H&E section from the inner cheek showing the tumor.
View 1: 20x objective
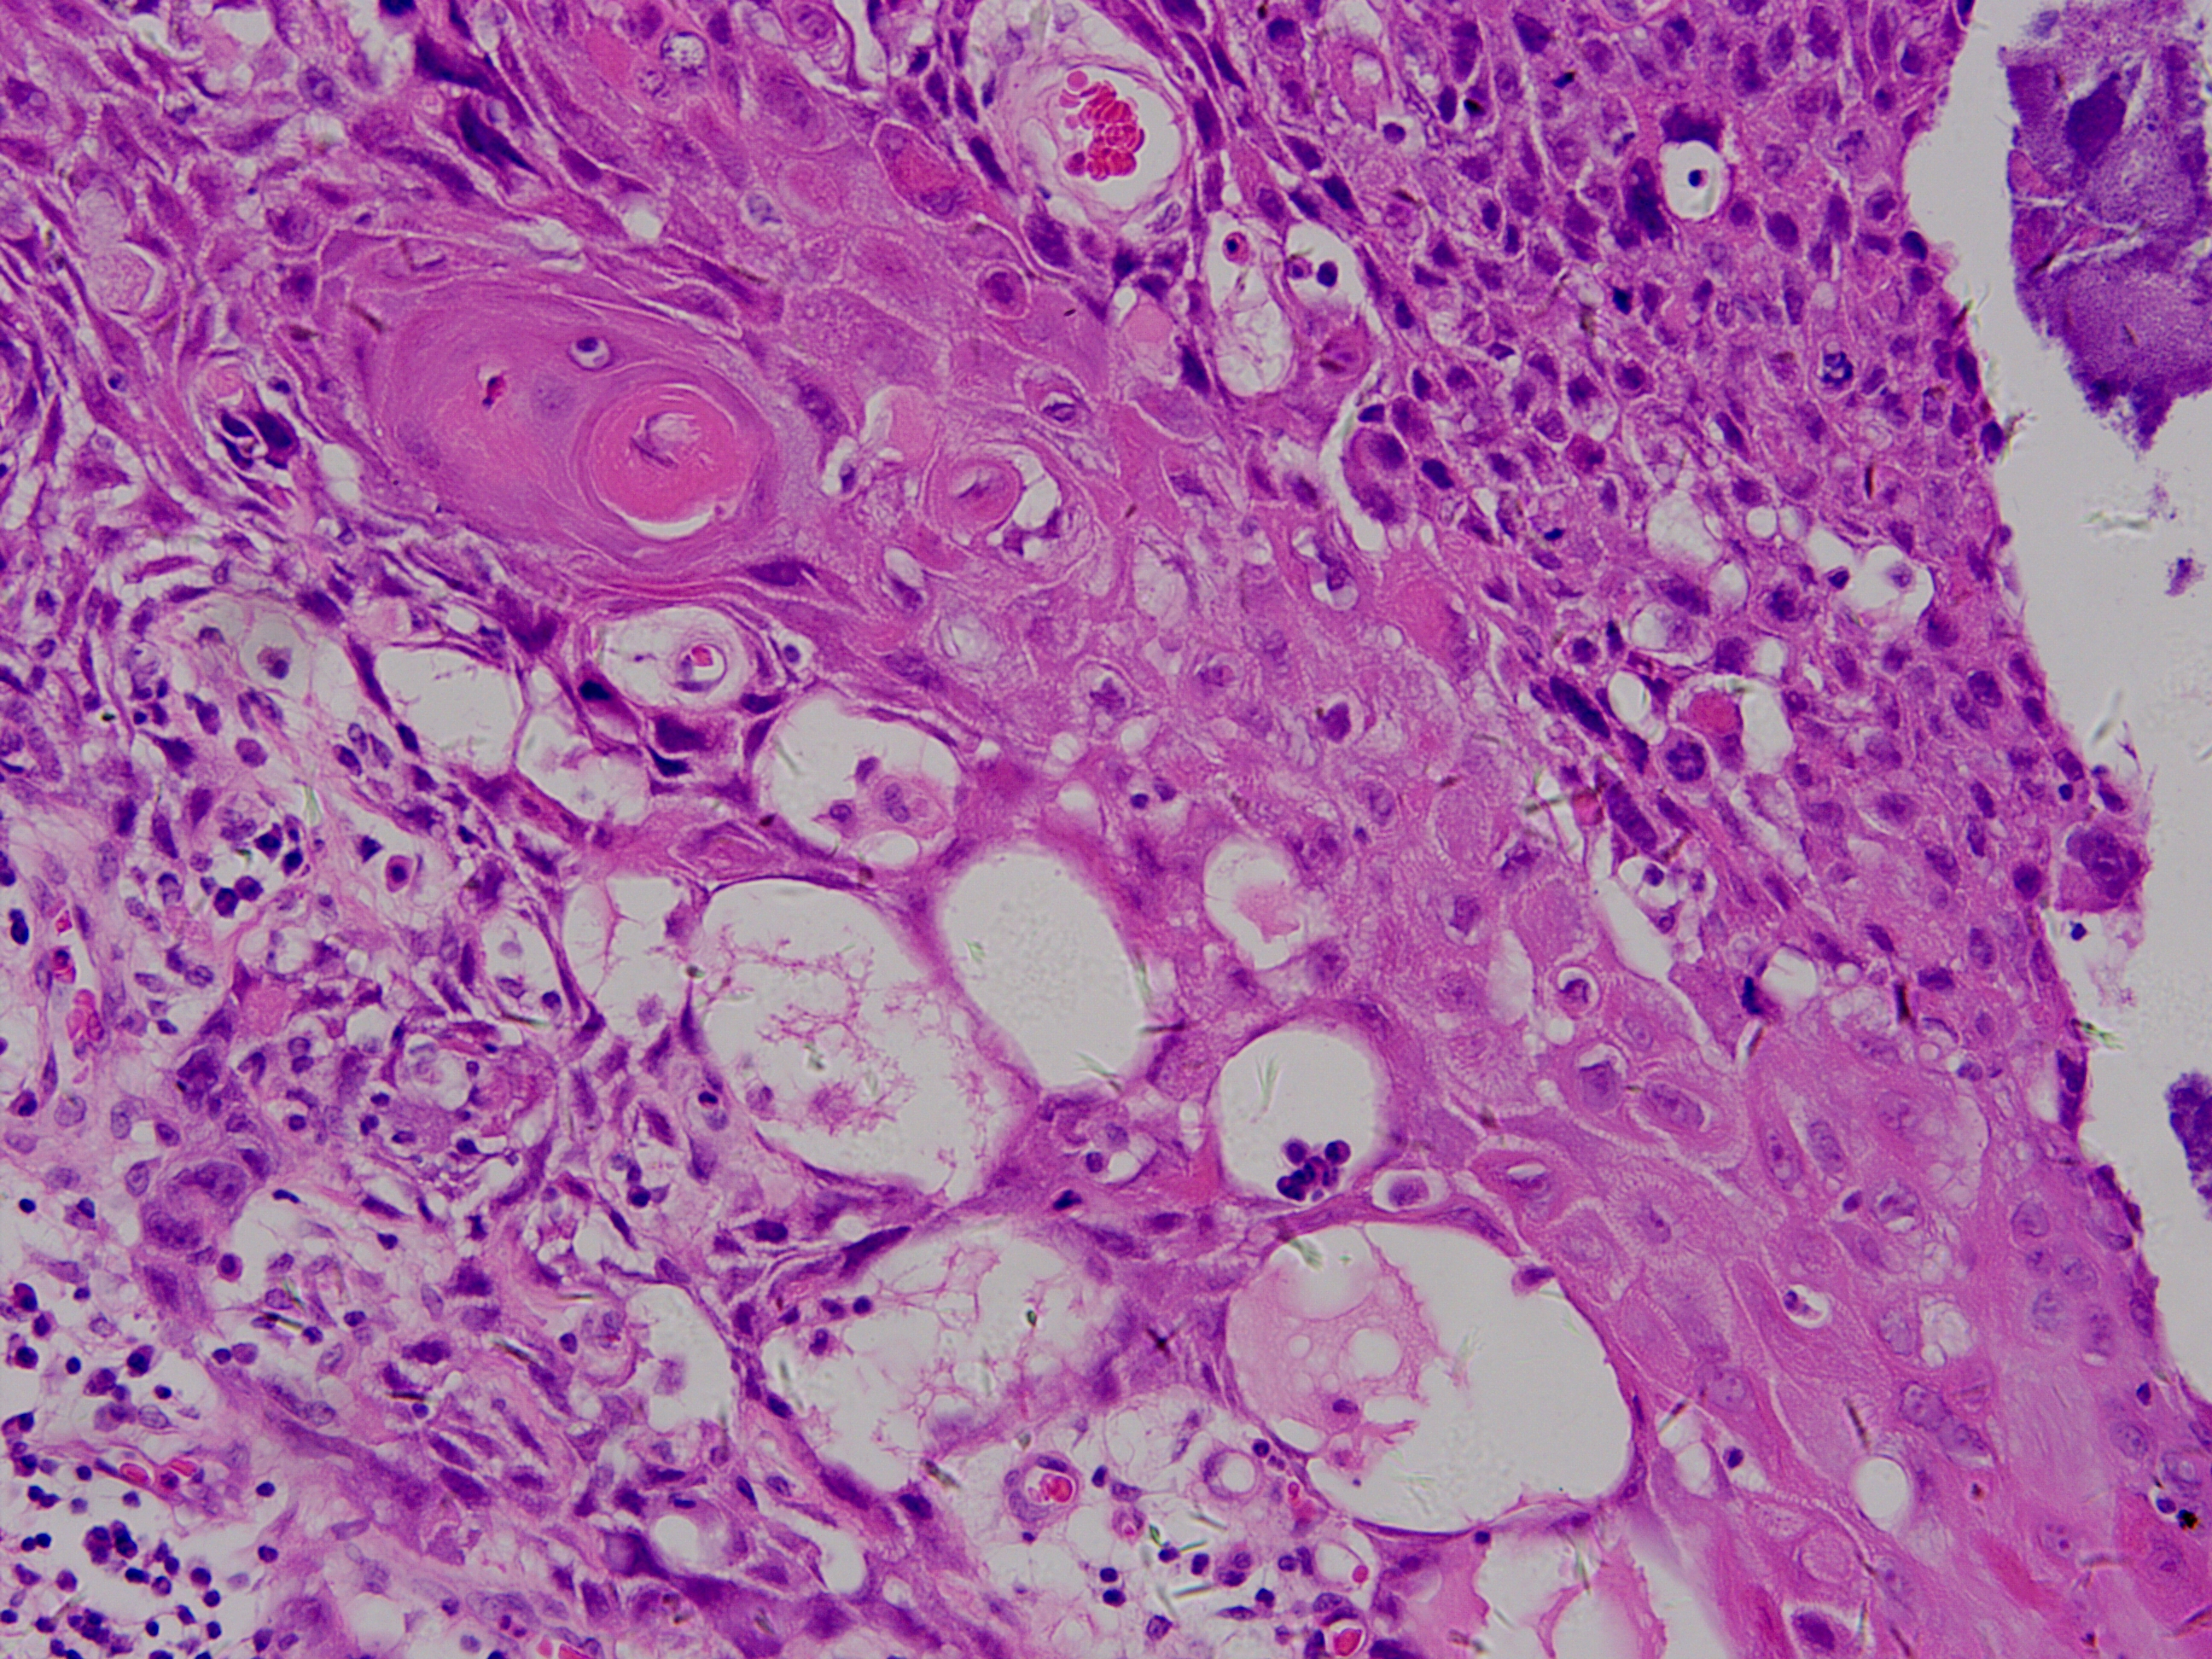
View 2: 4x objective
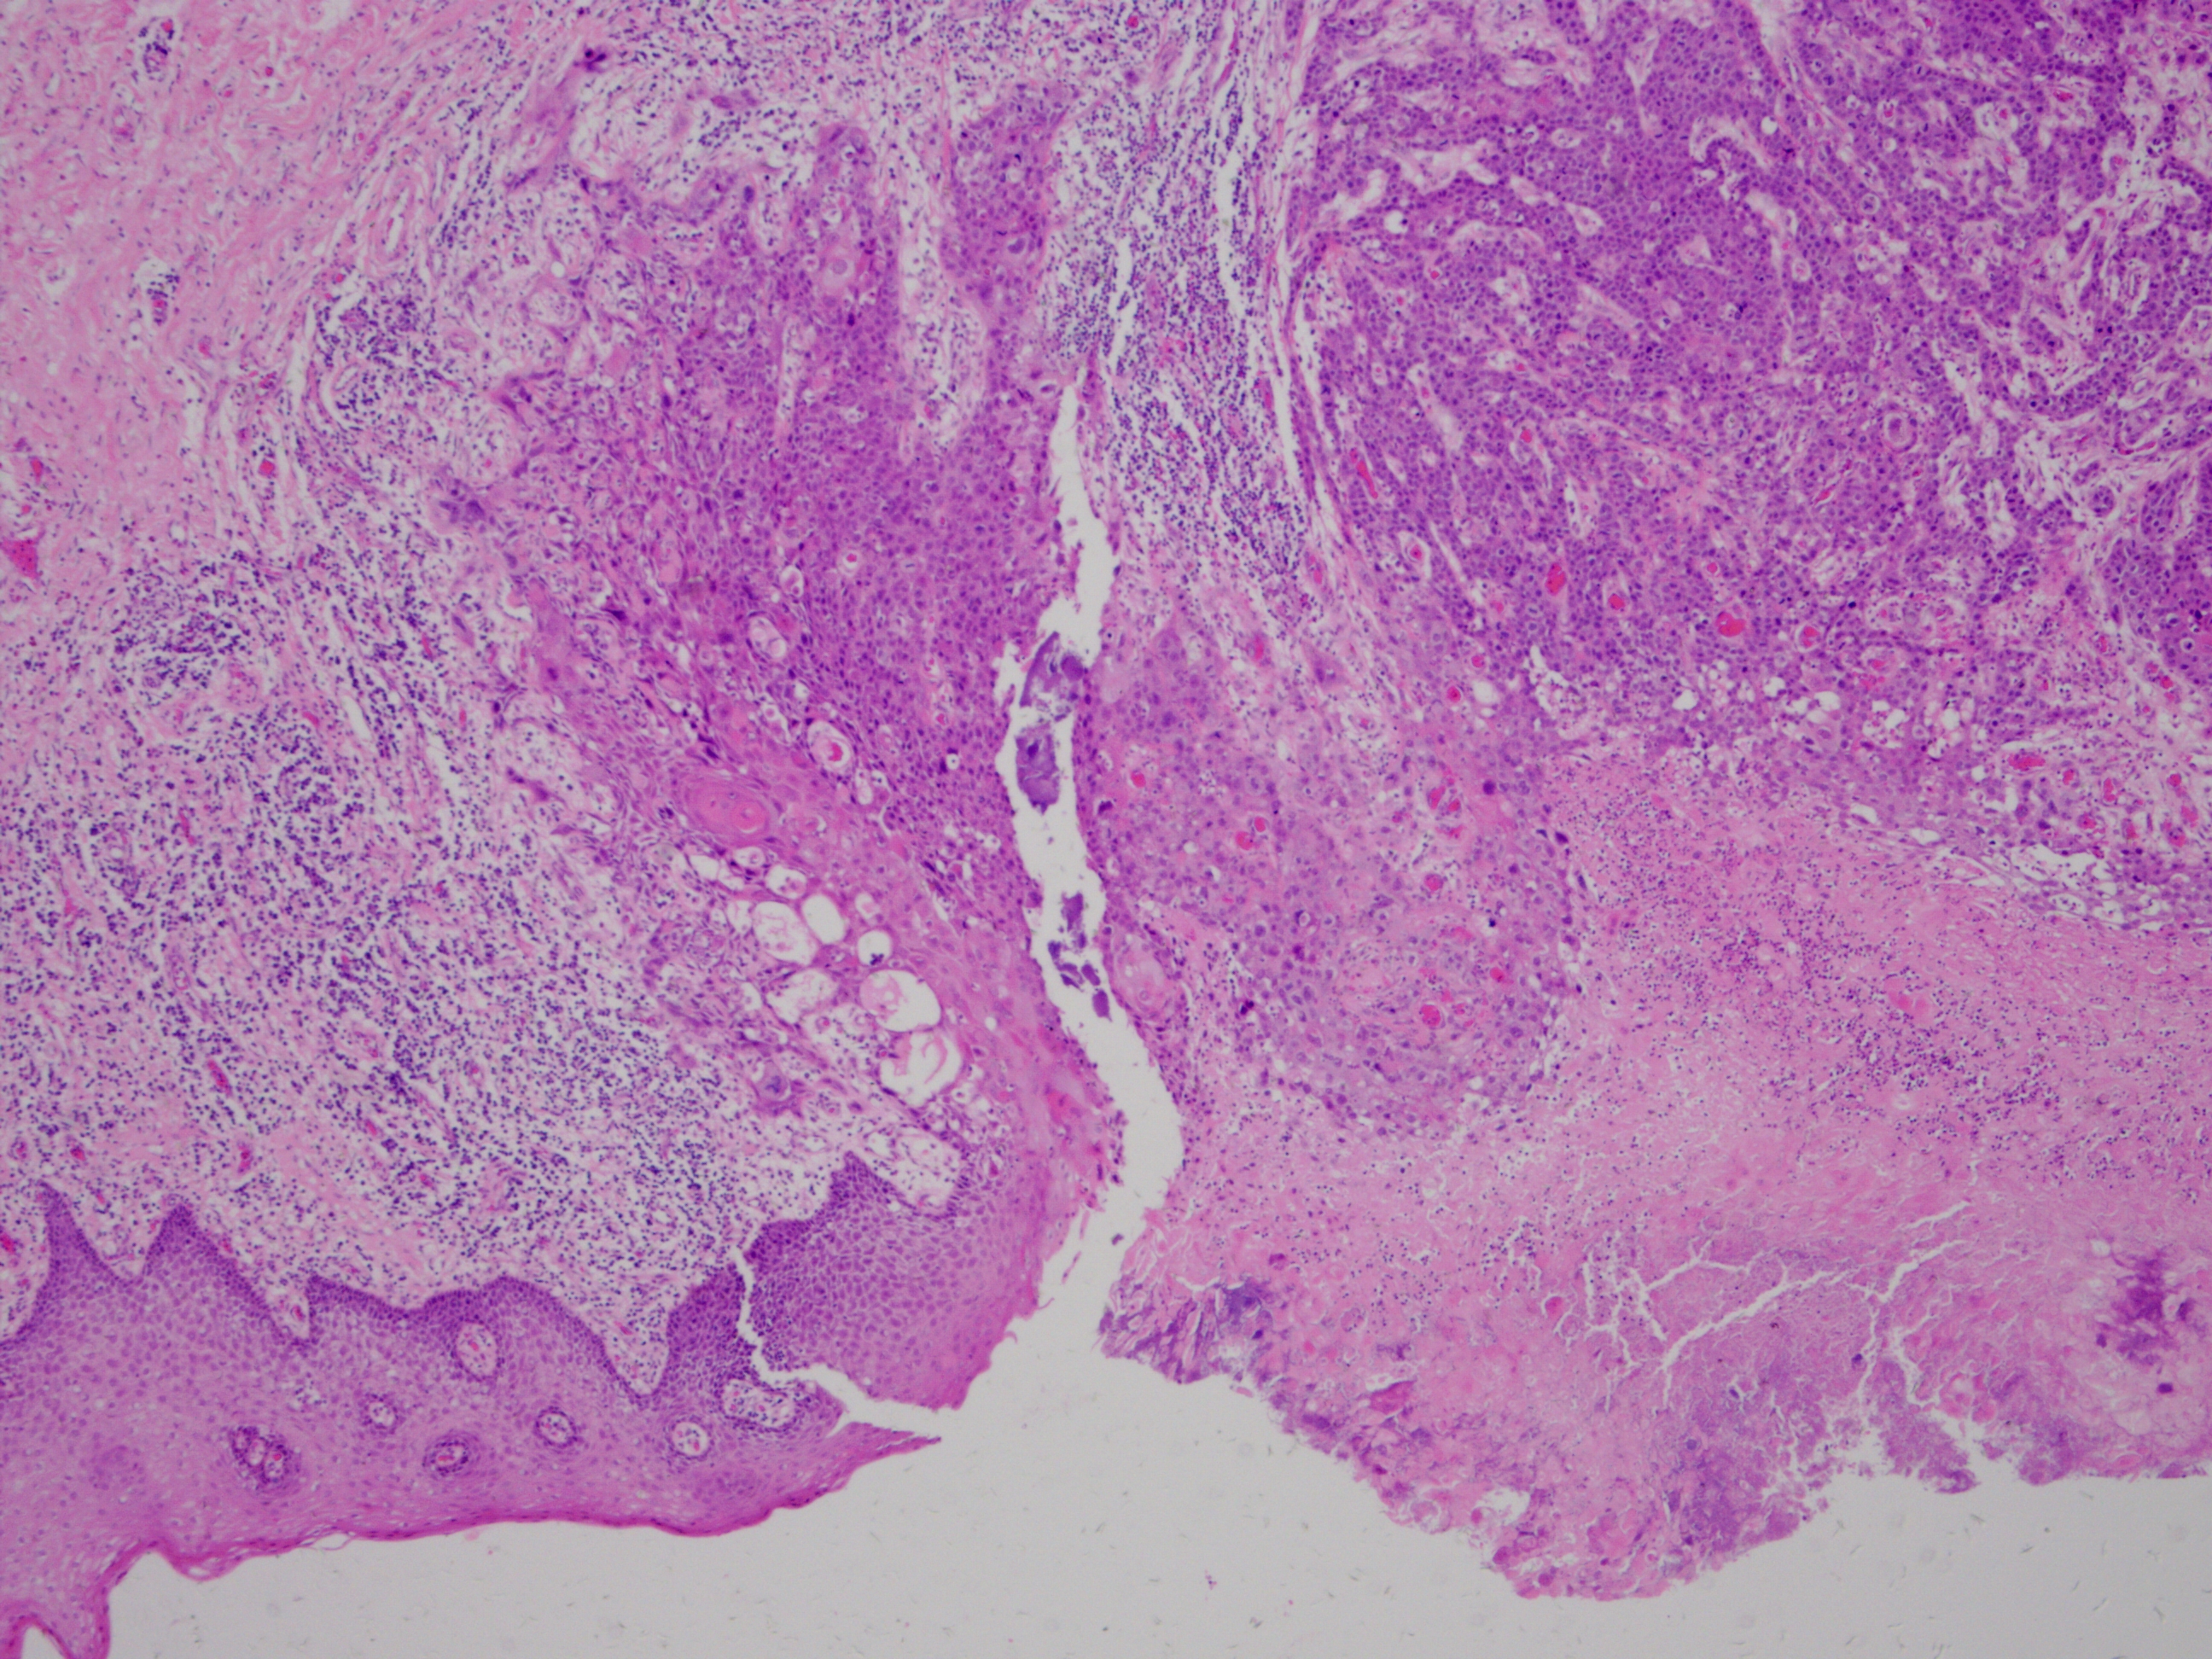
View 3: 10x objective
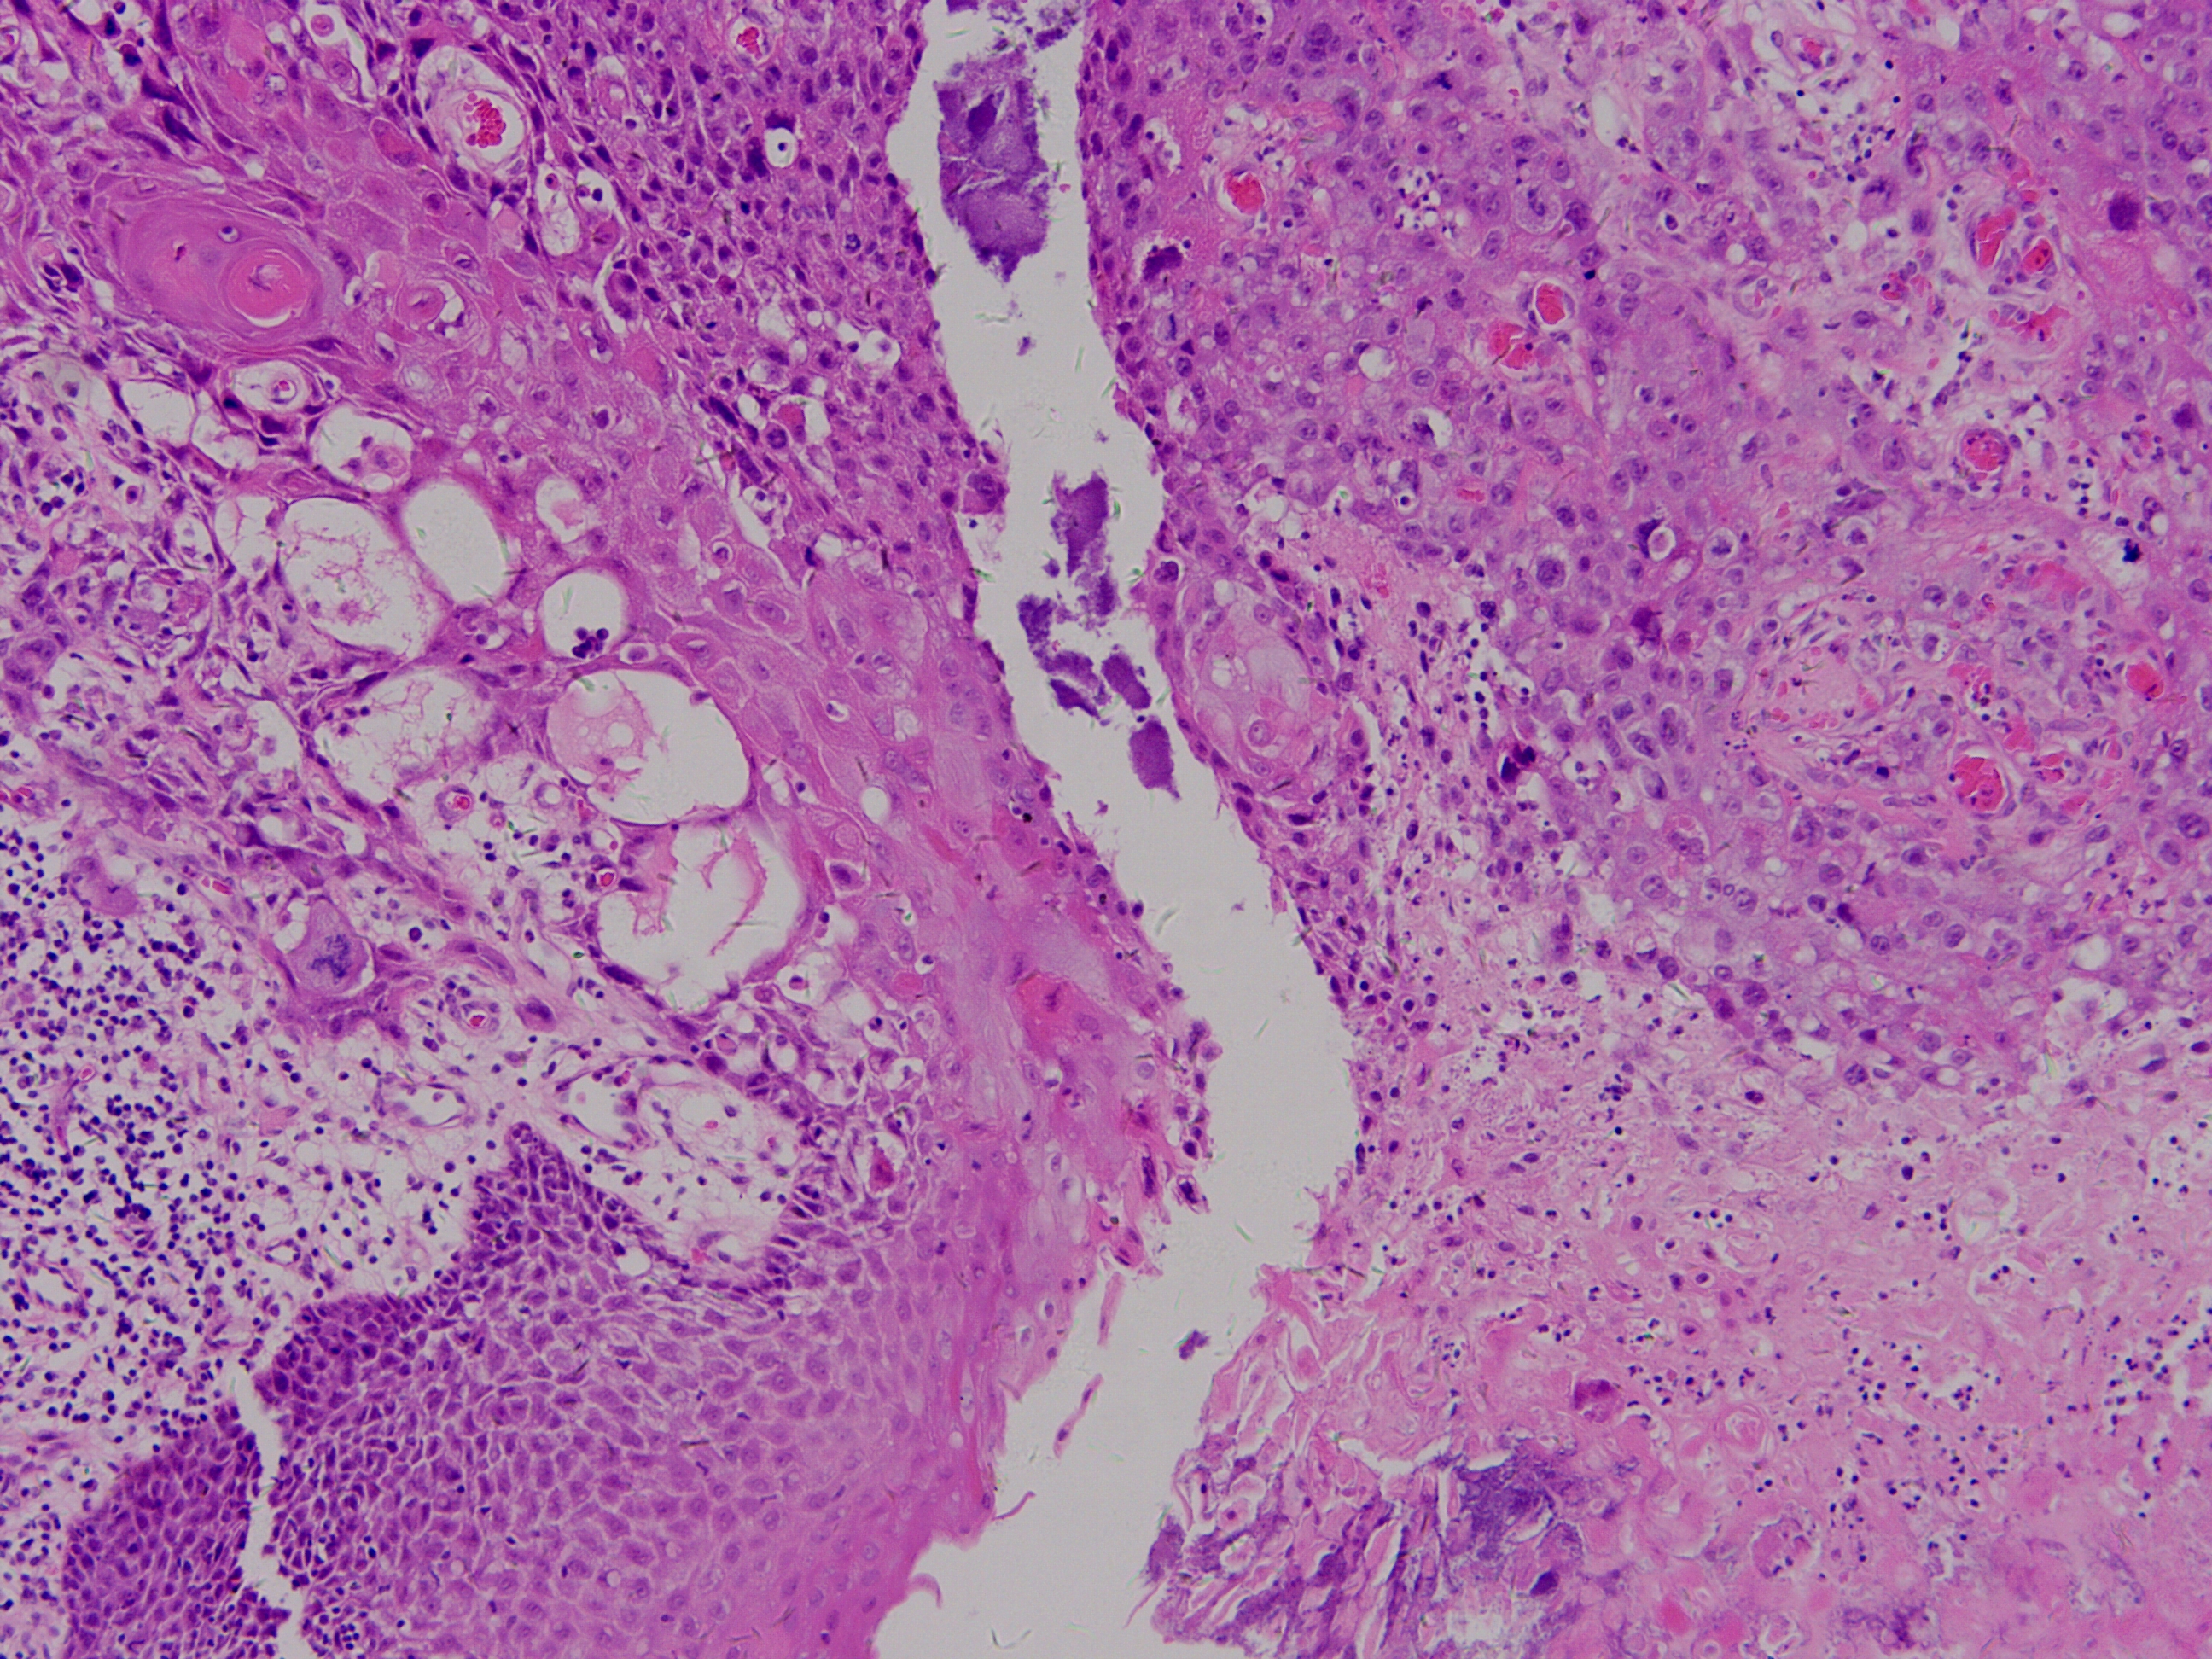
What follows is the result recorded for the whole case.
Diagnosis: oral squamous cell carcinoma
Tumor differentiation: moderately differentiated